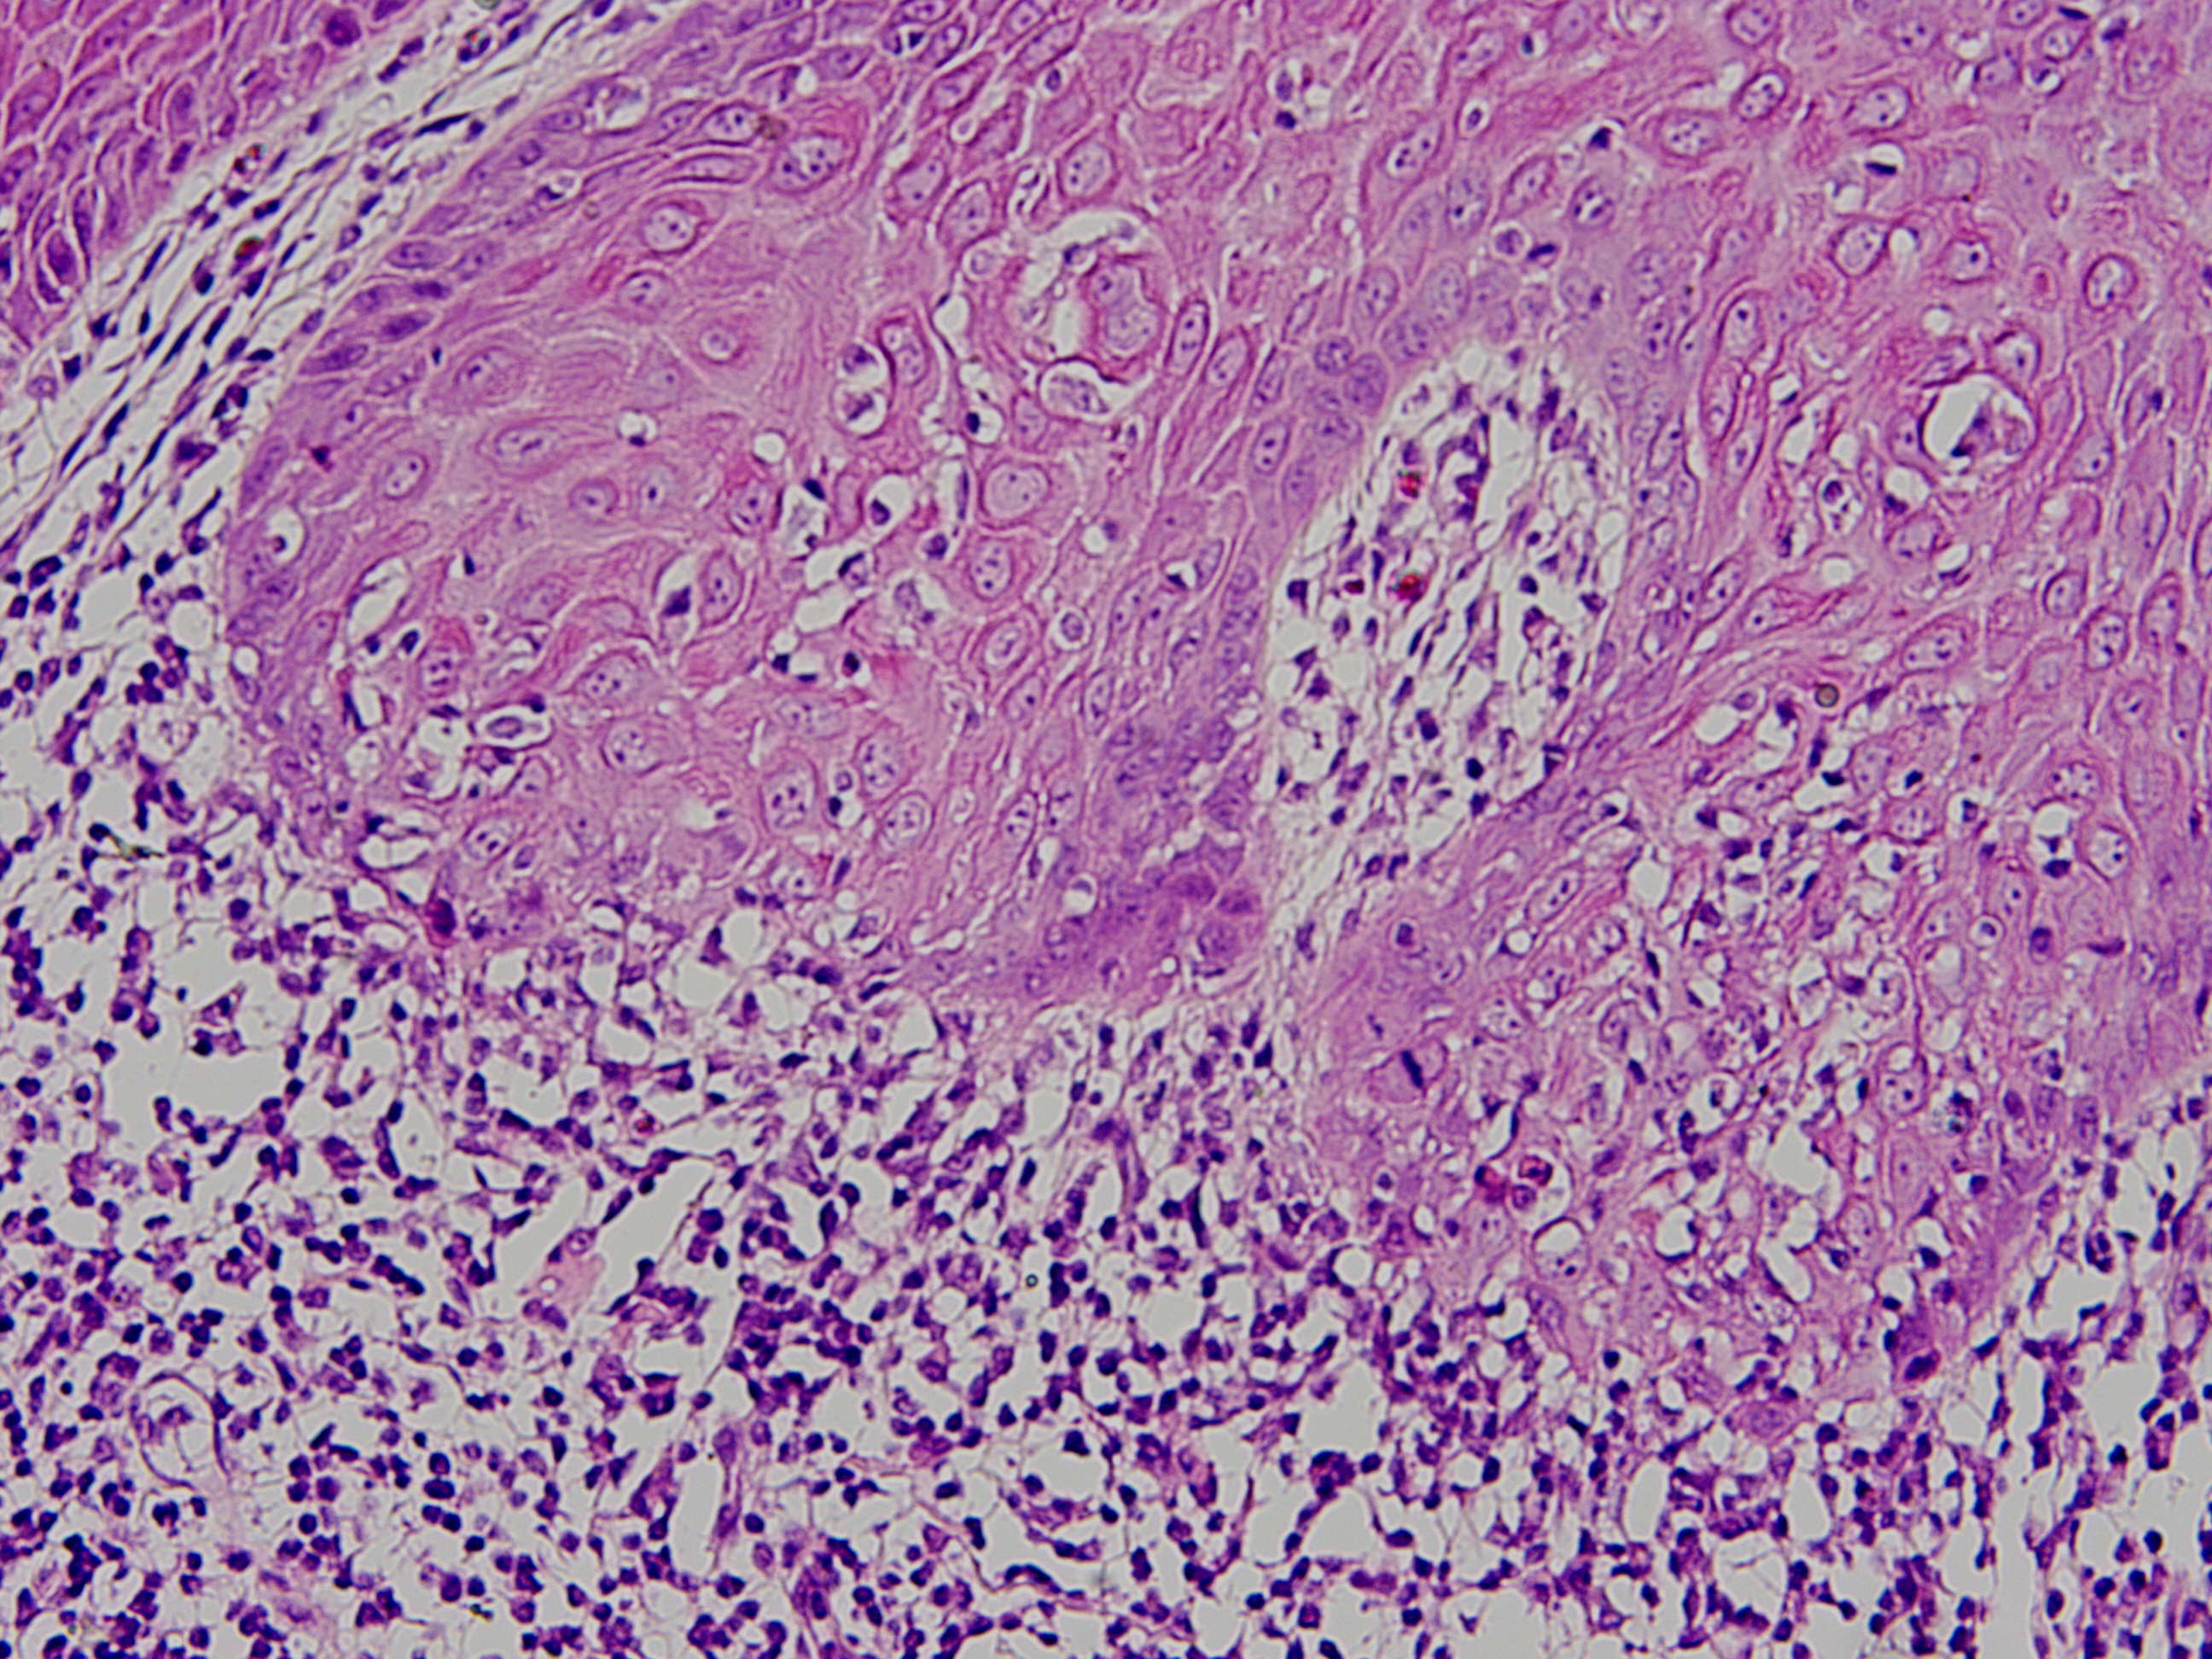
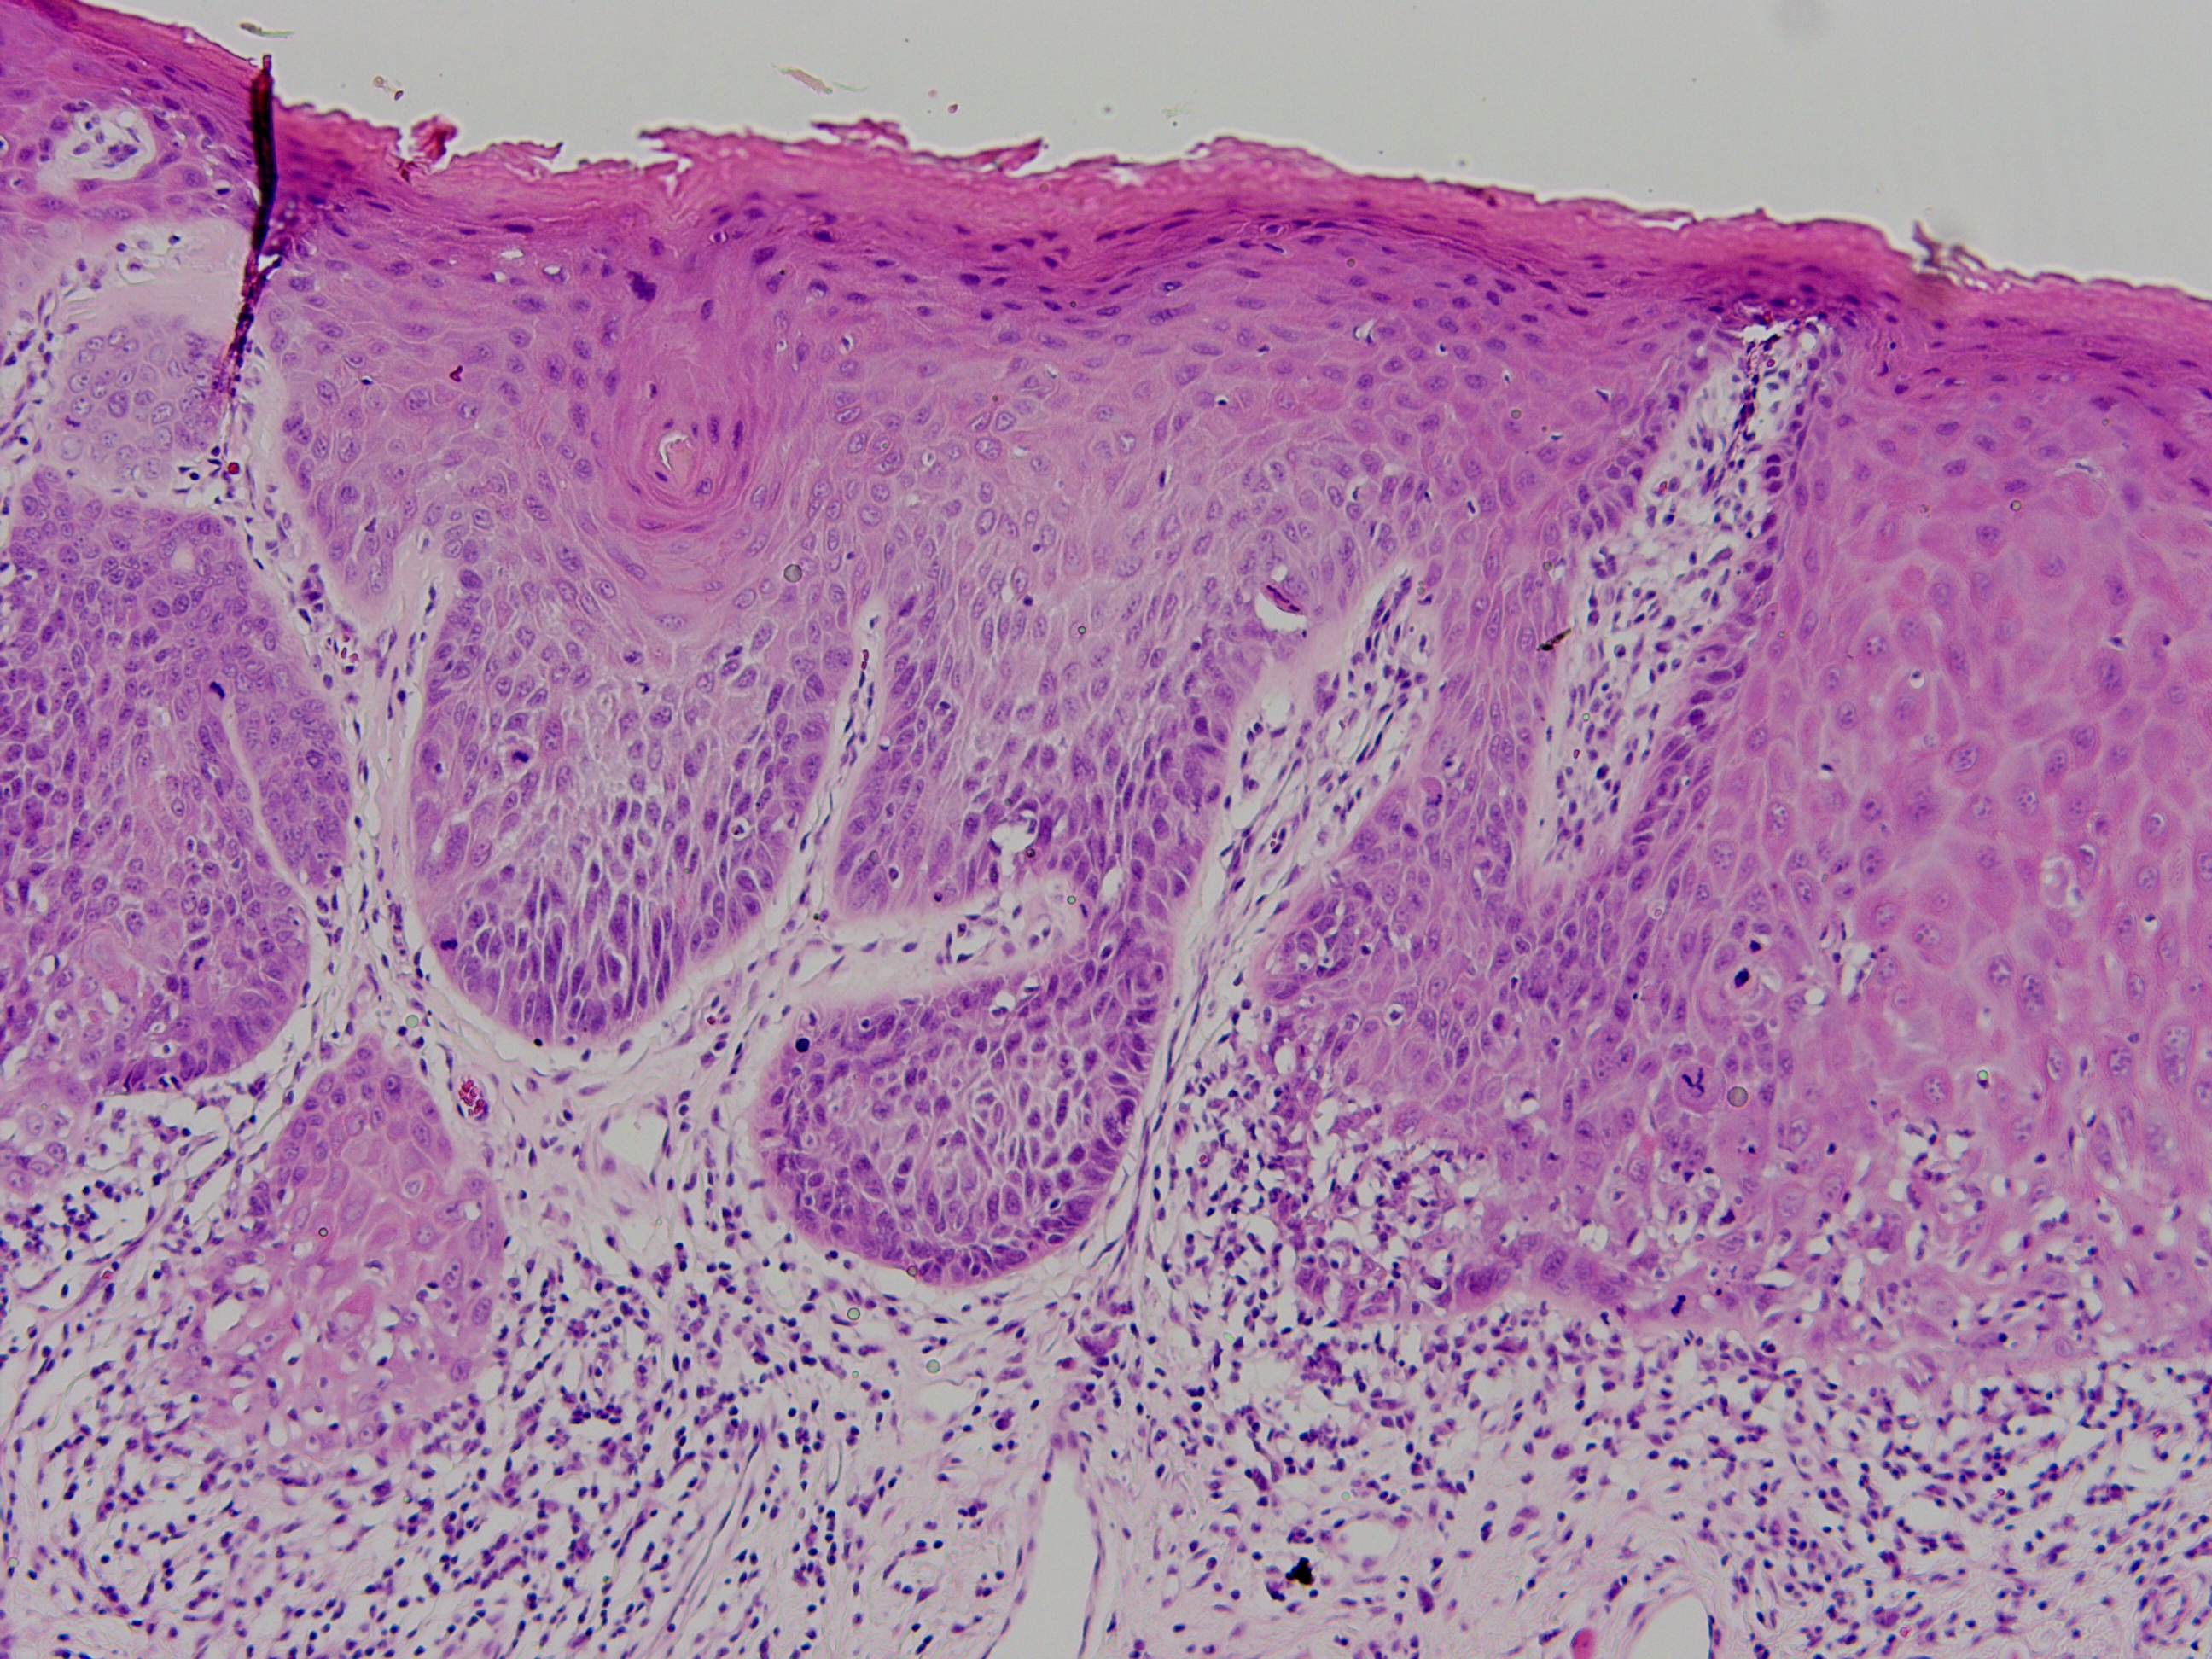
Above: original magnification ×100.
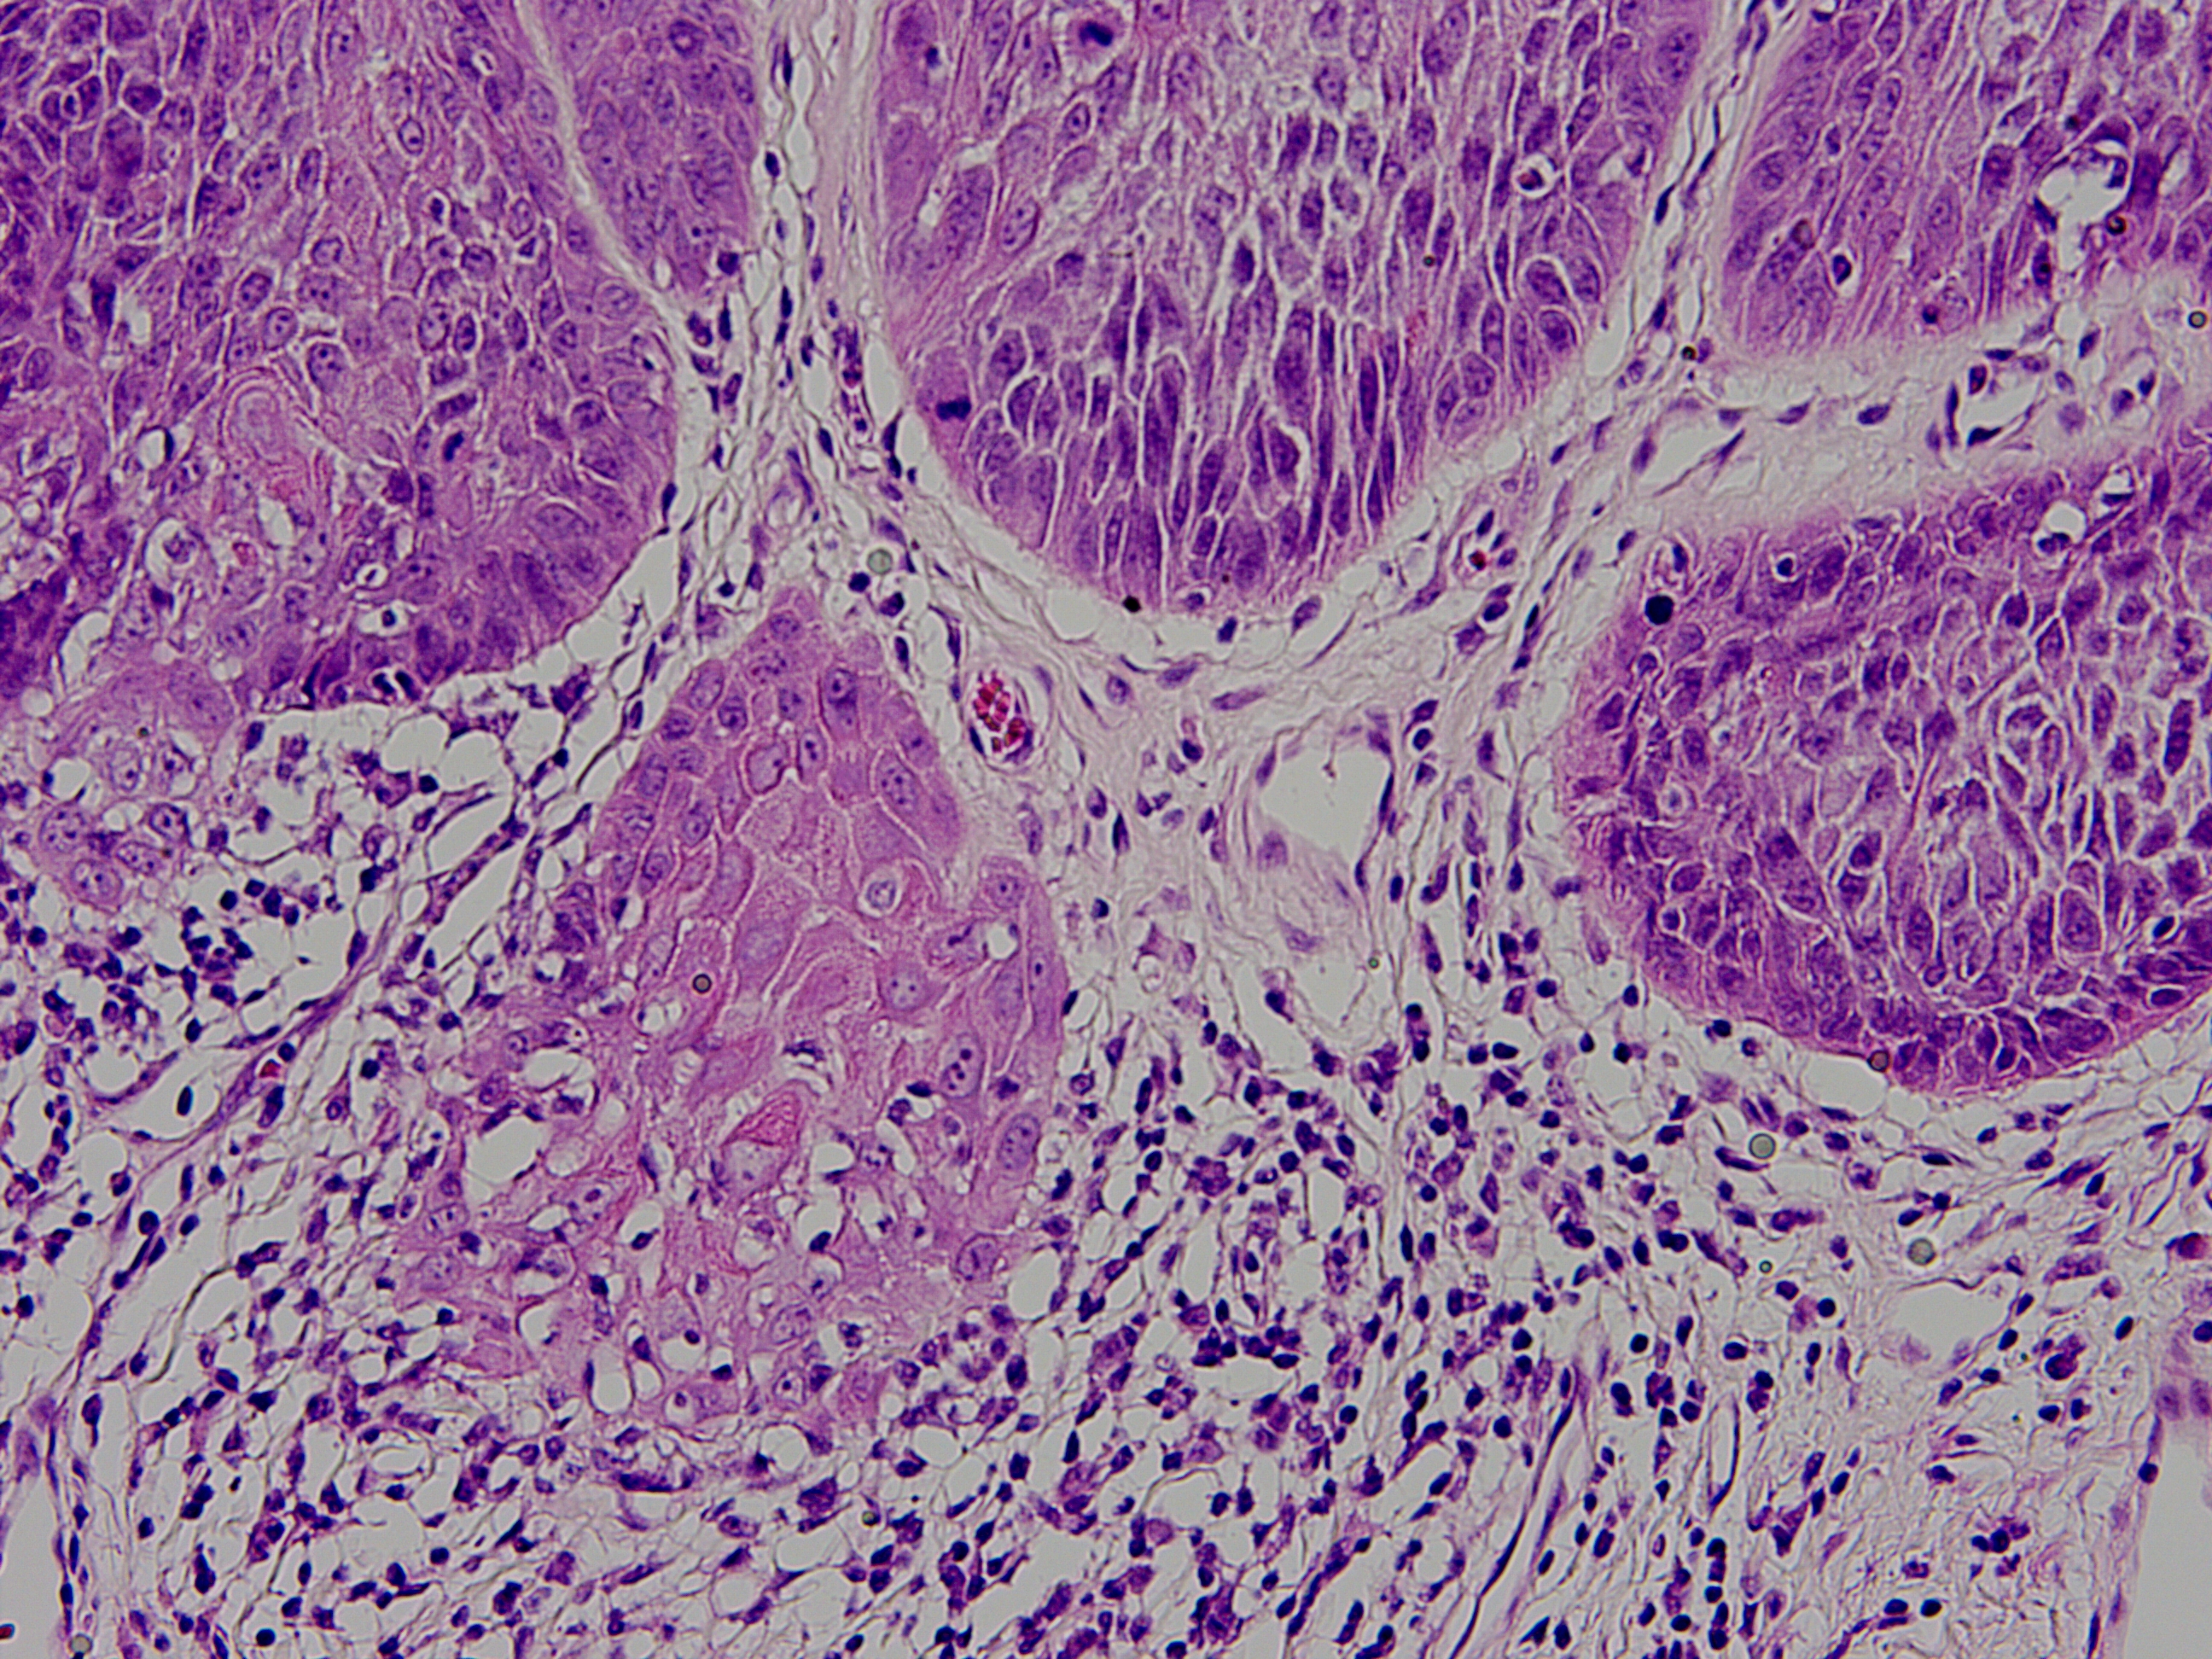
Above: original magnification ×200.
Hematoxylin and eosin section from the tongue, with the tumor core photographed through the microscope.
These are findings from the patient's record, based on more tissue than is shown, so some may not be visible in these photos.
The patient's tumor was reported as oral squamous cell carcinoma, well differentiated. The record shows no vascular invasion, perineural invasion or lymph node metastasis. The resection margin was clear of tumor.